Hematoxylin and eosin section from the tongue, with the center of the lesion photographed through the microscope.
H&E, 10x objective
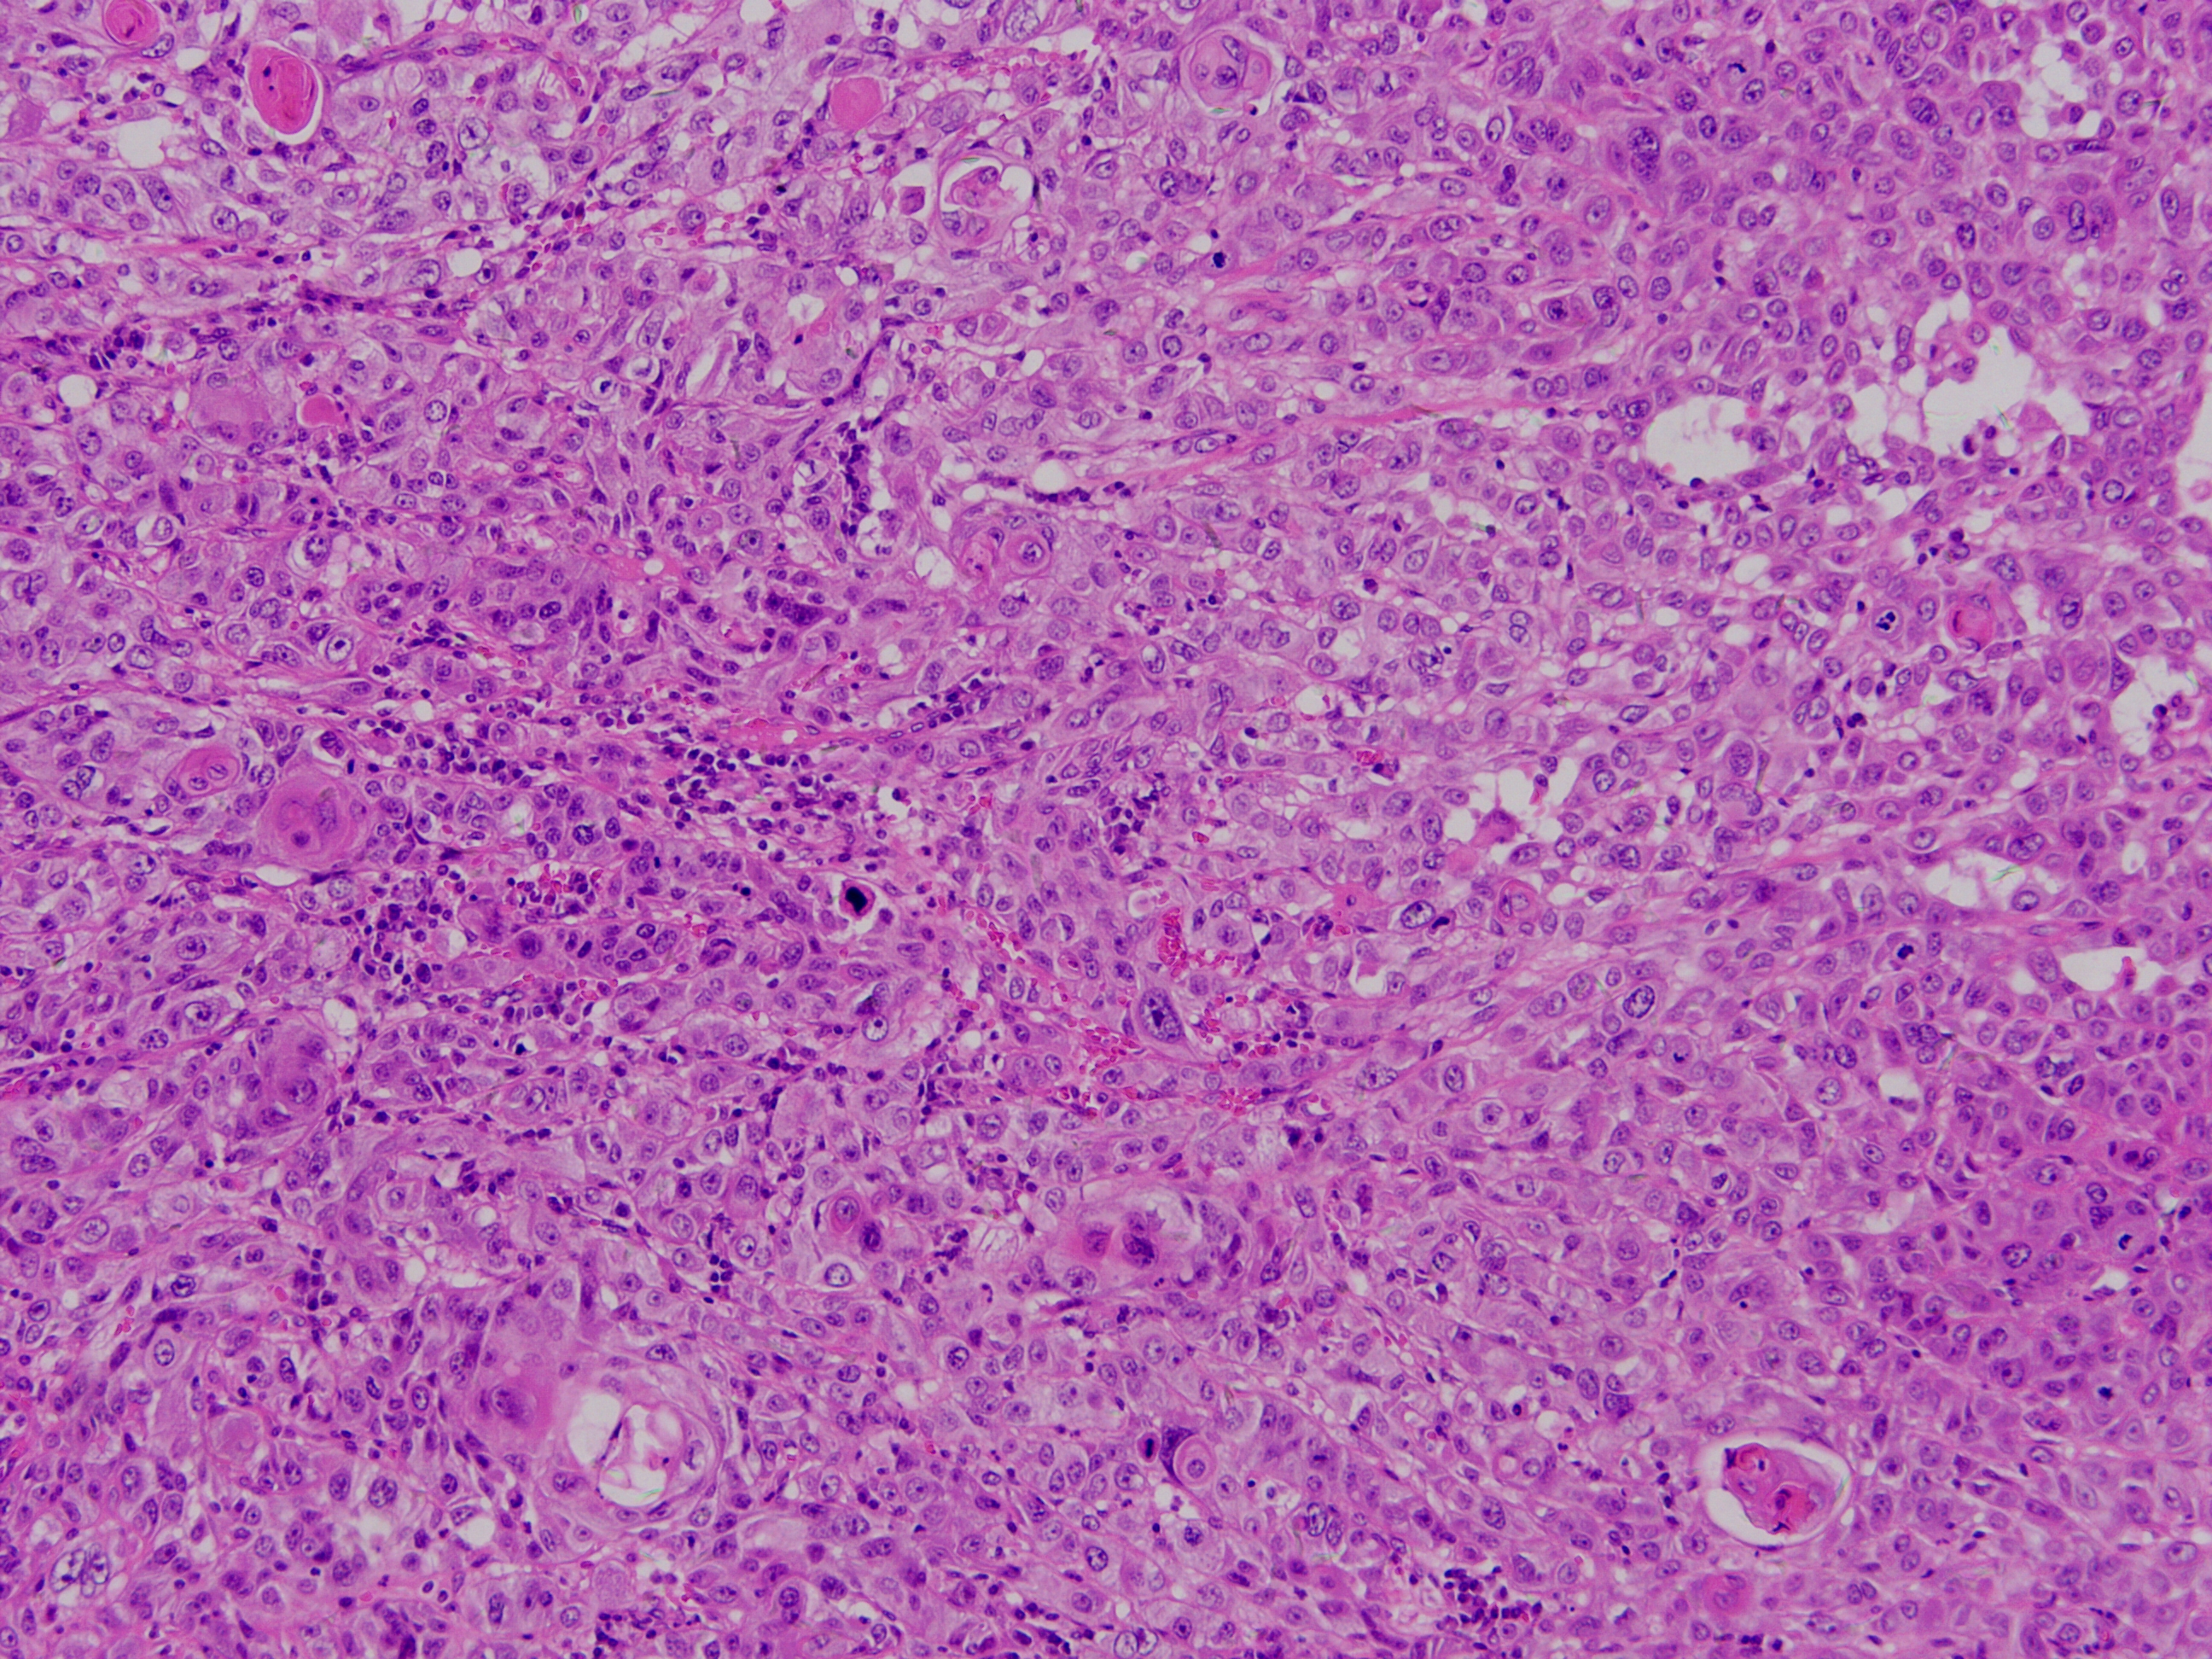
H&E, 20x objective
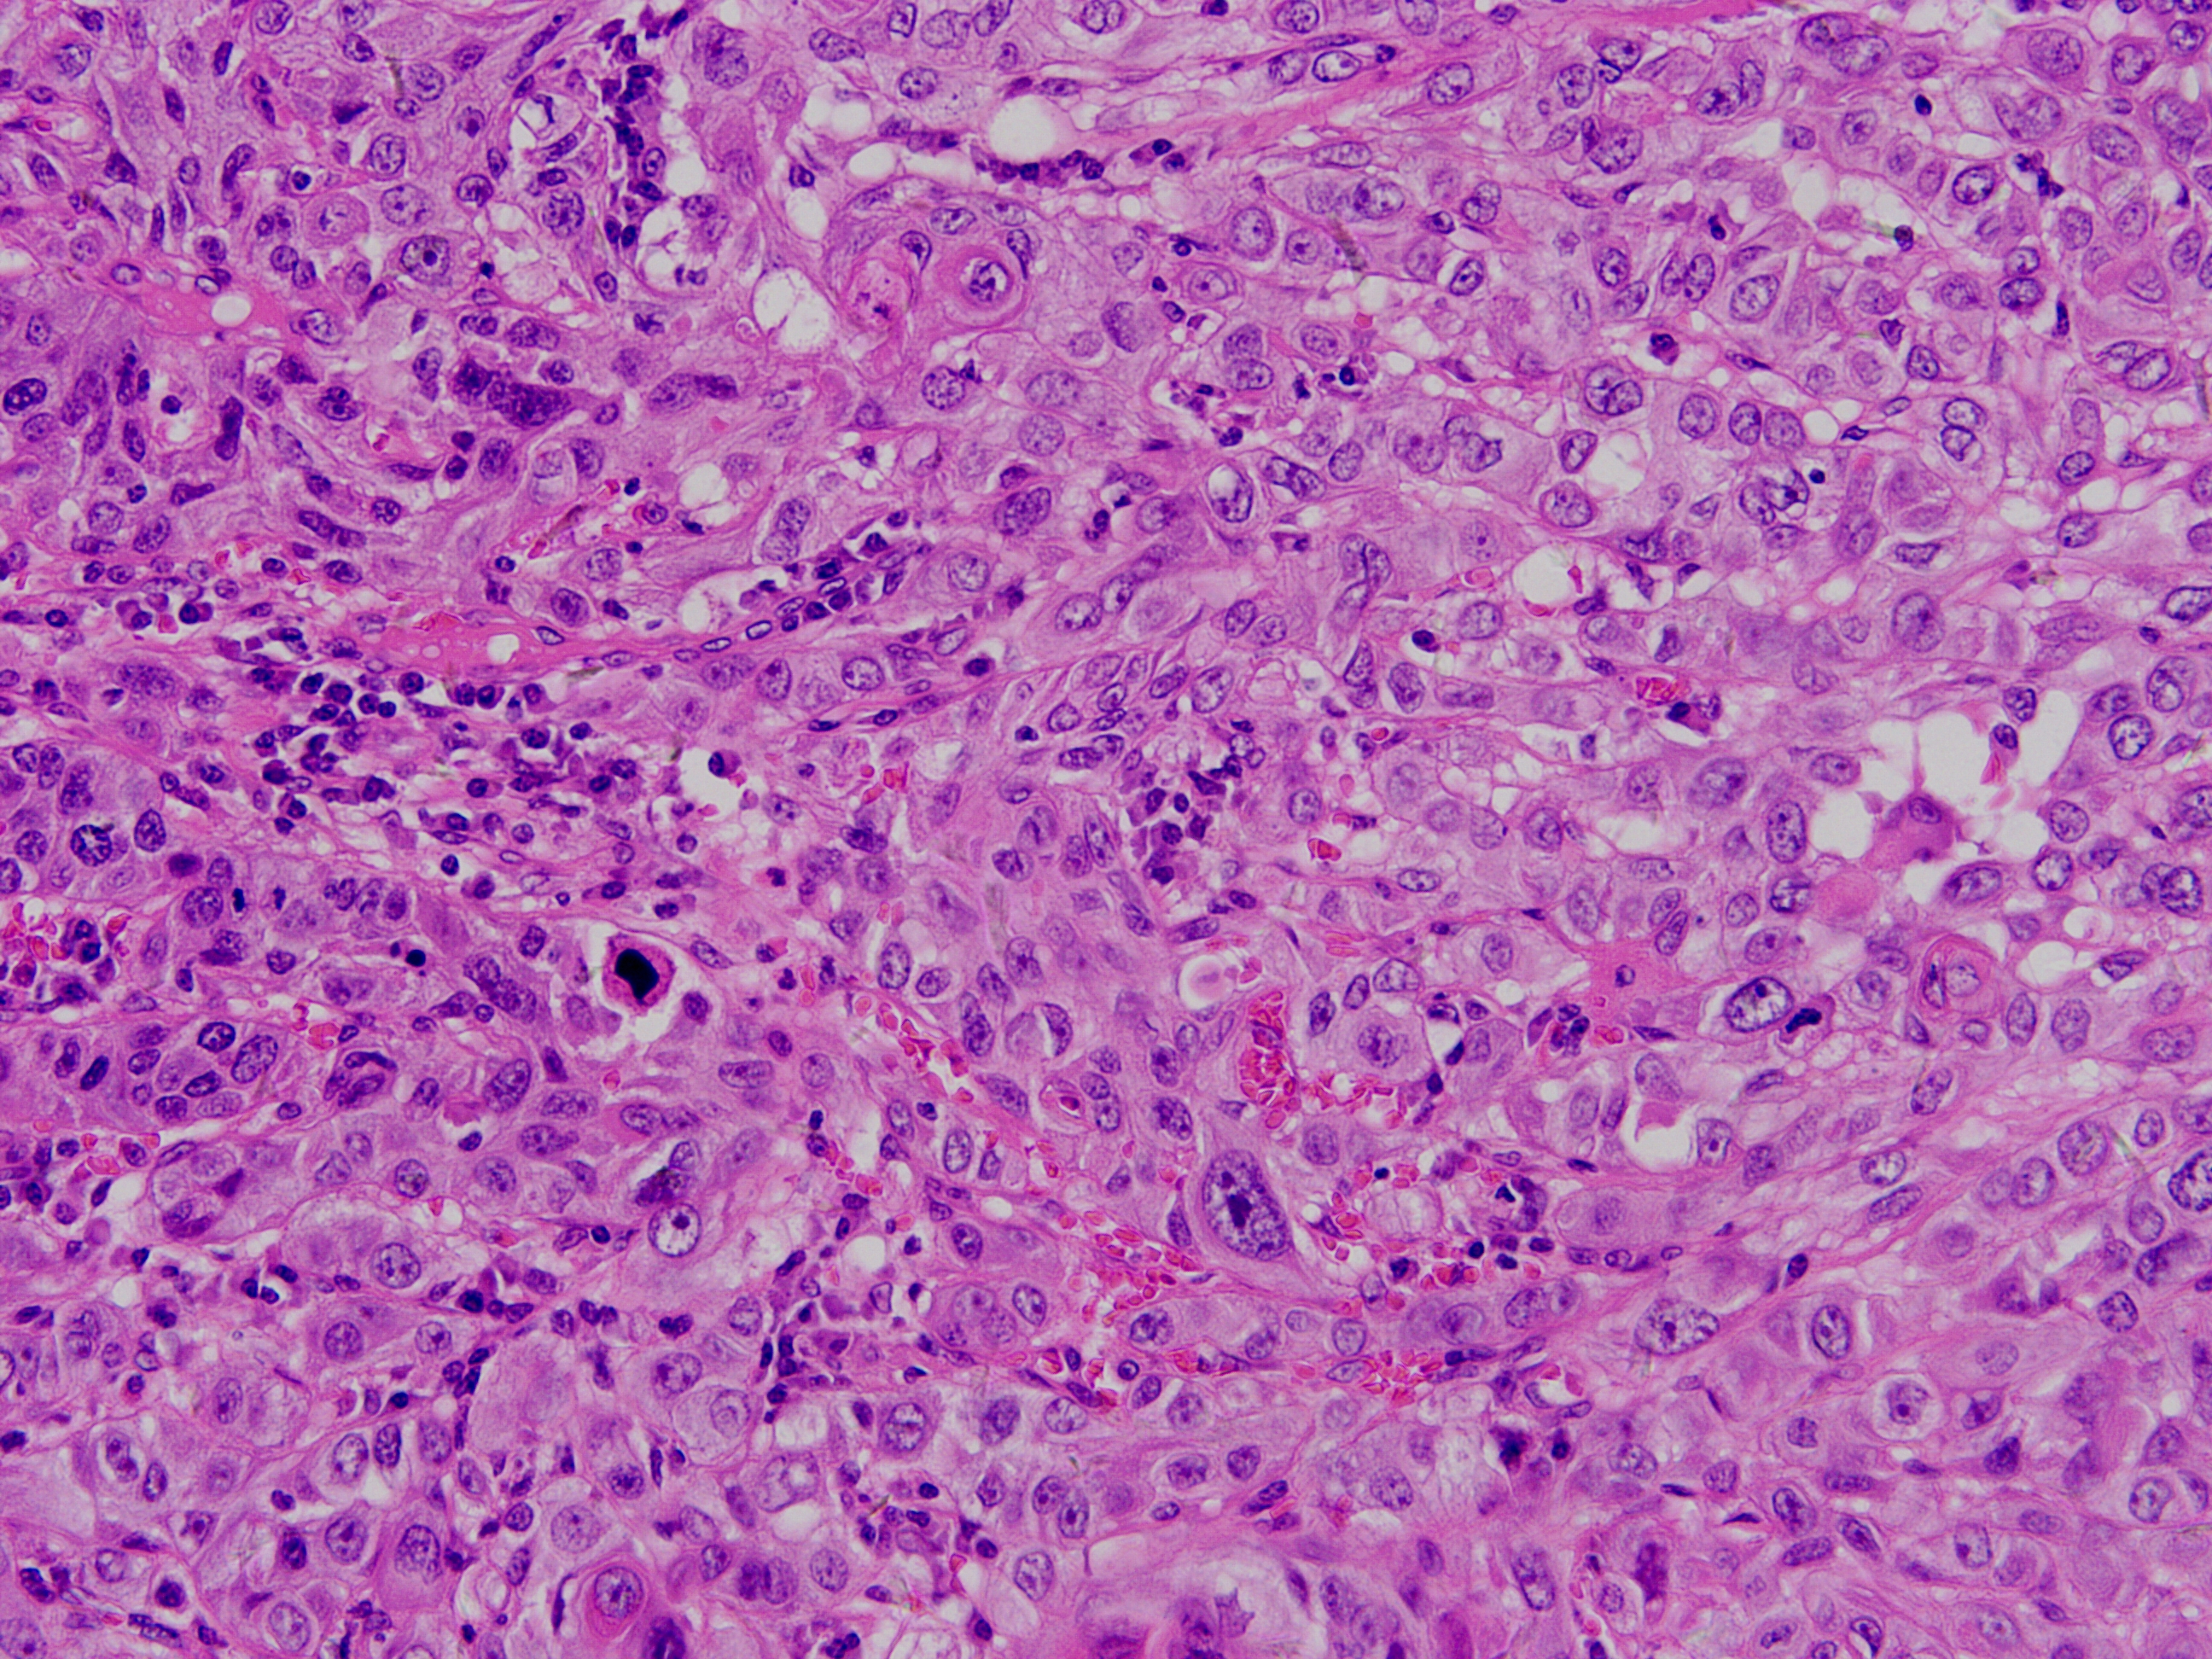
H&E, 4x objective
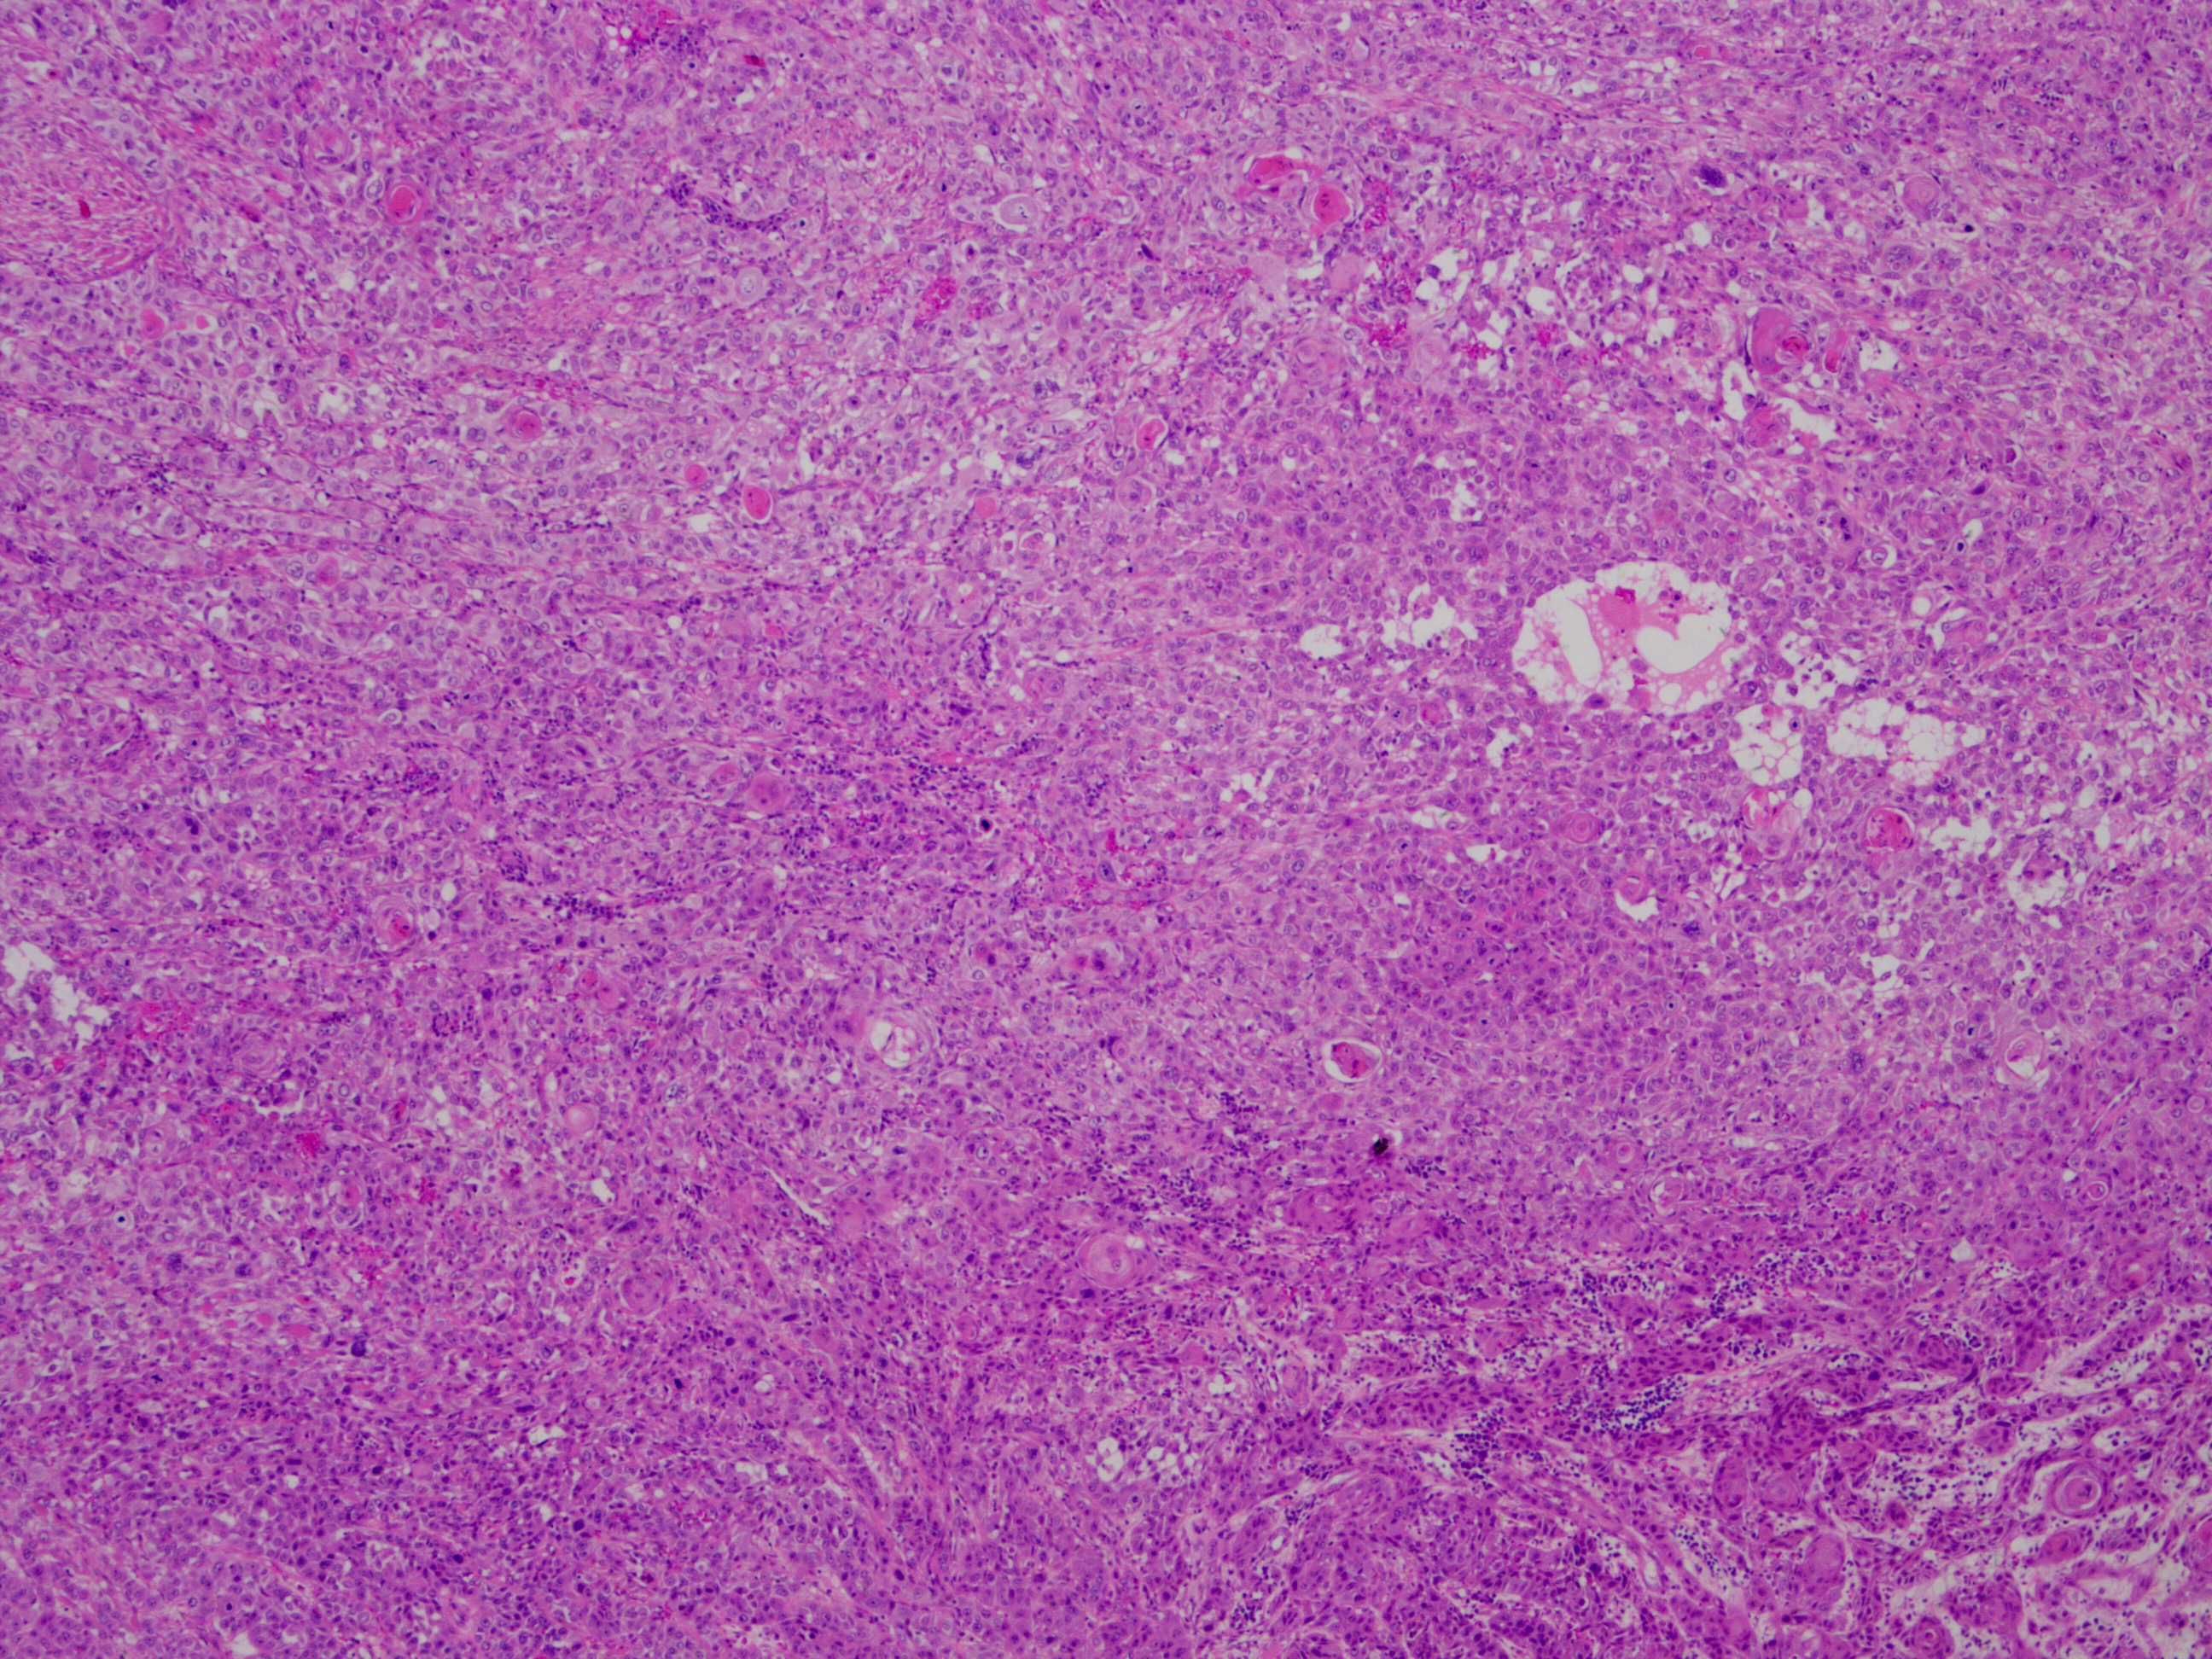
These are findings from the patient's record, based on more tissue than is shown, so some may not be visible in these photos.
The diagnosis is squamous cell carcinoma, poorly differentiated. There is no record of perineural invasion, vascular invasion or regional lymph node metastasis. The resection margin was clear of tumor.